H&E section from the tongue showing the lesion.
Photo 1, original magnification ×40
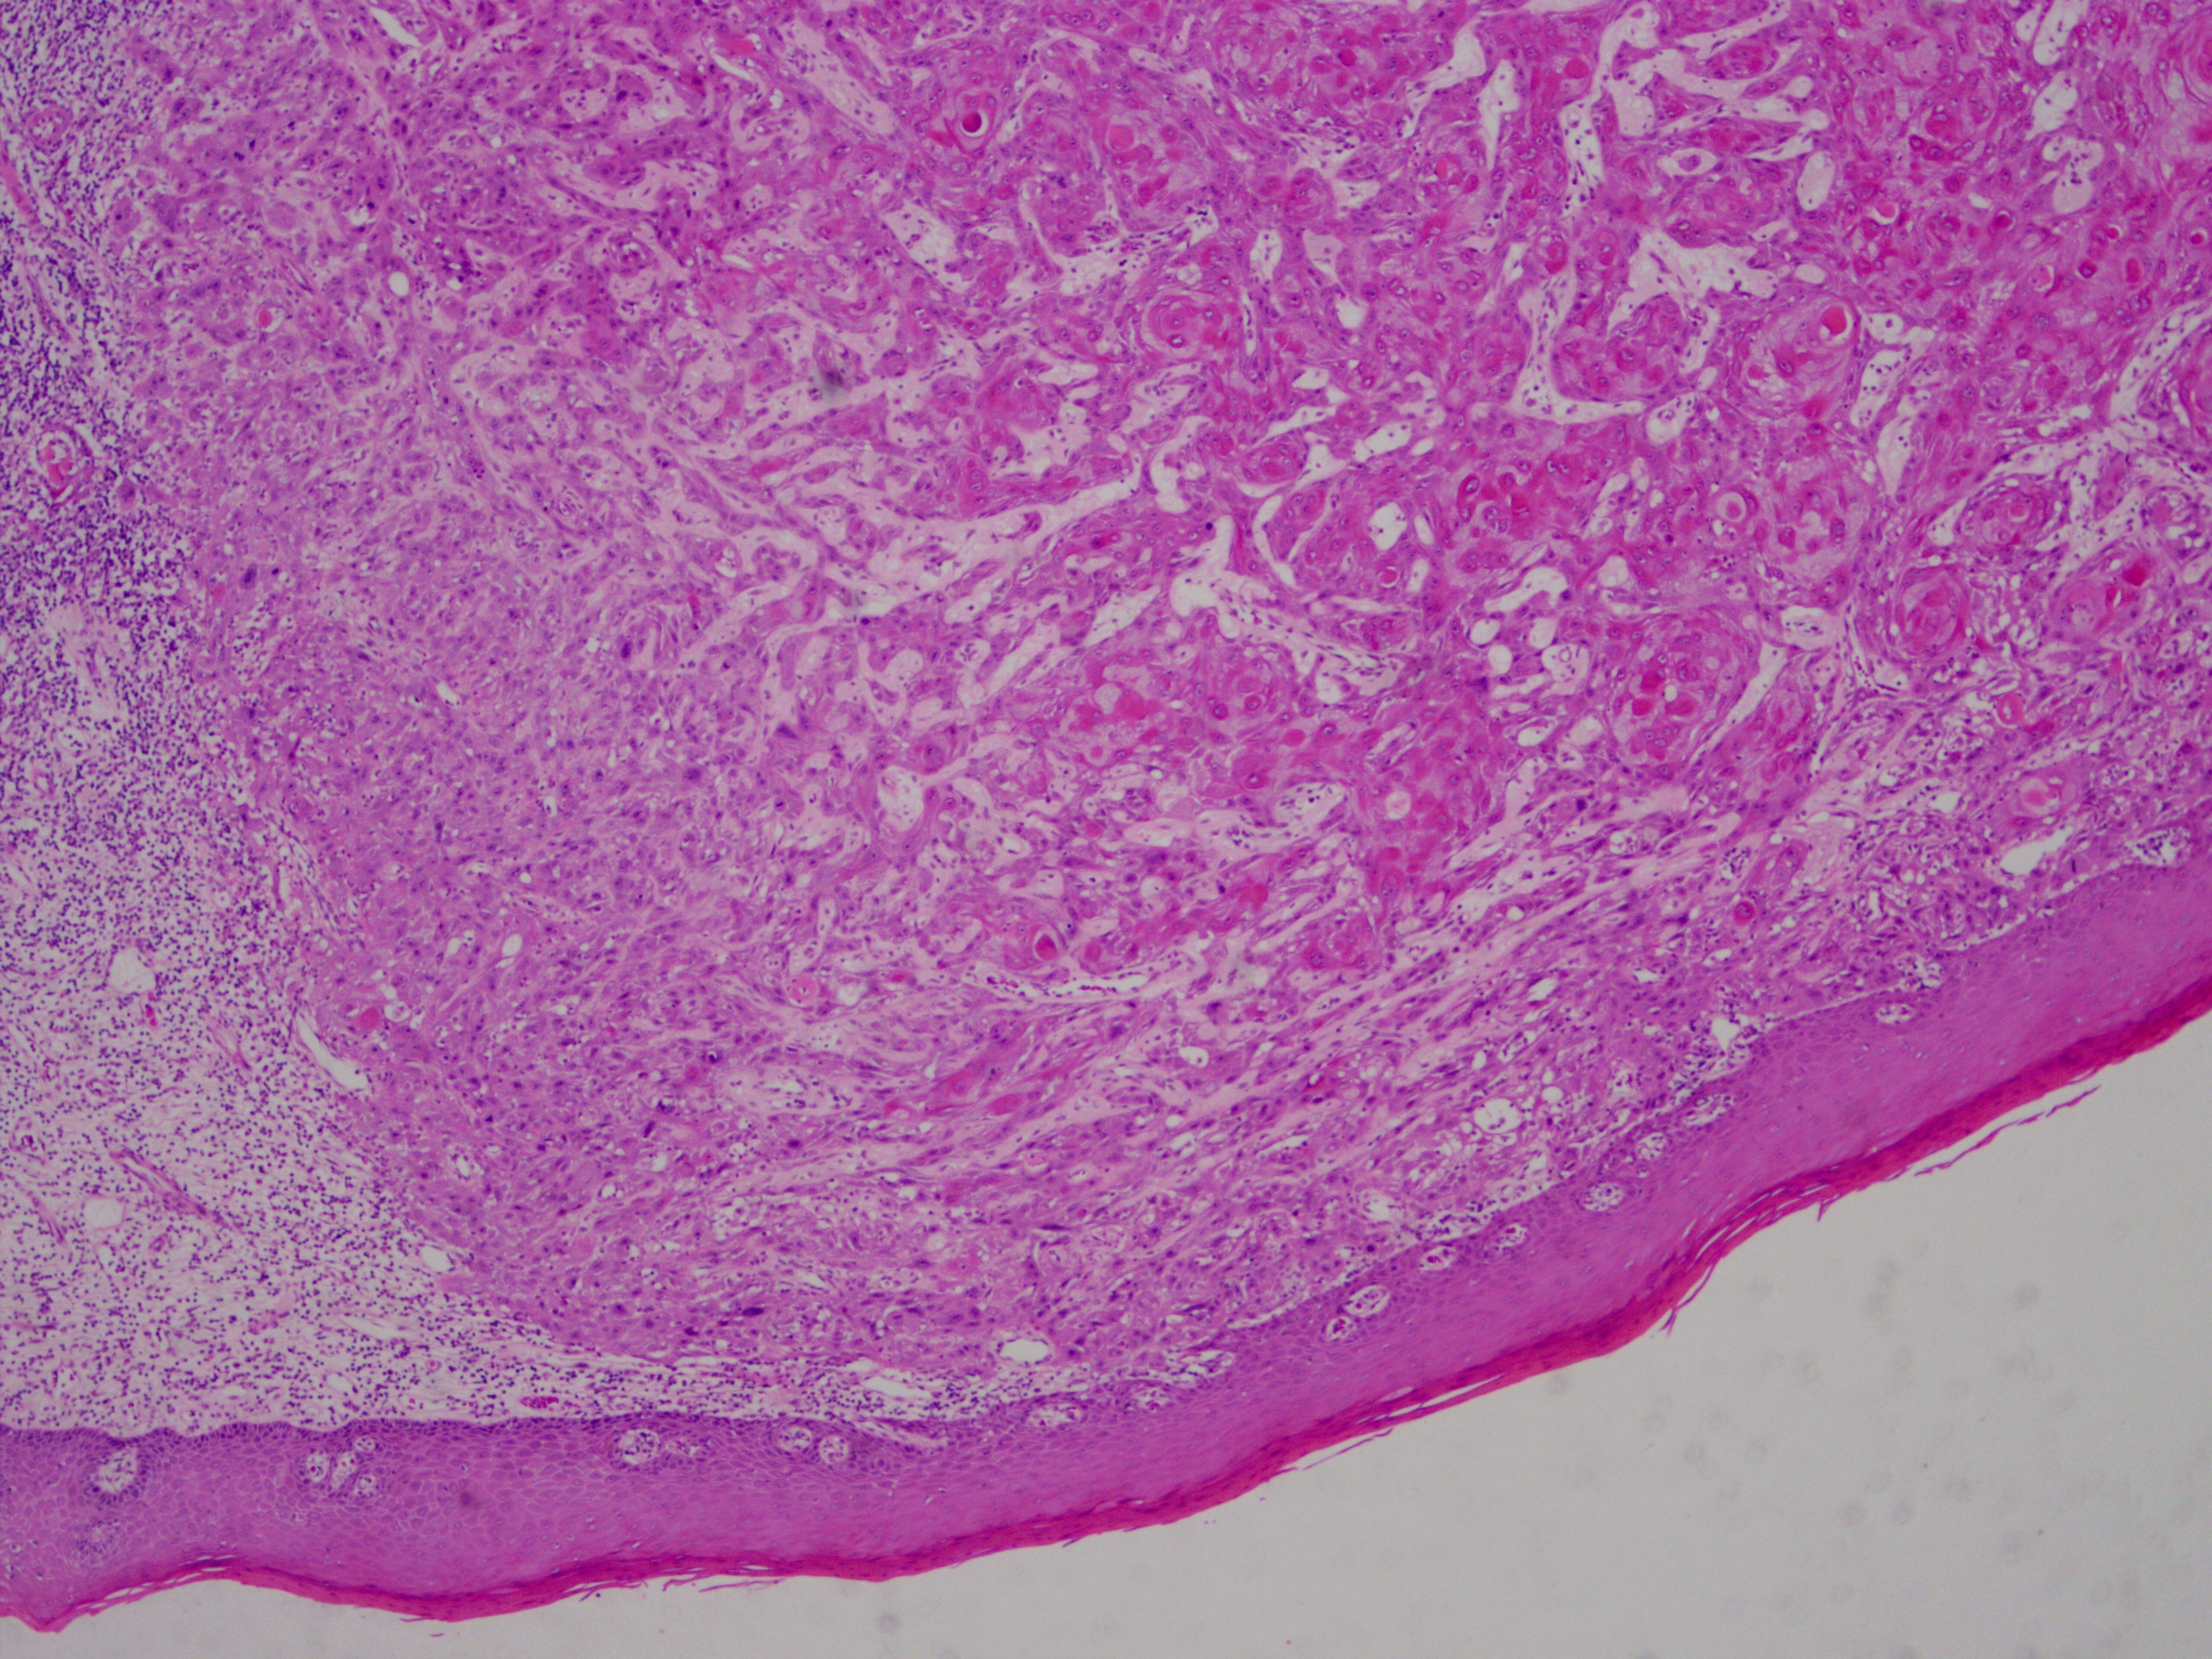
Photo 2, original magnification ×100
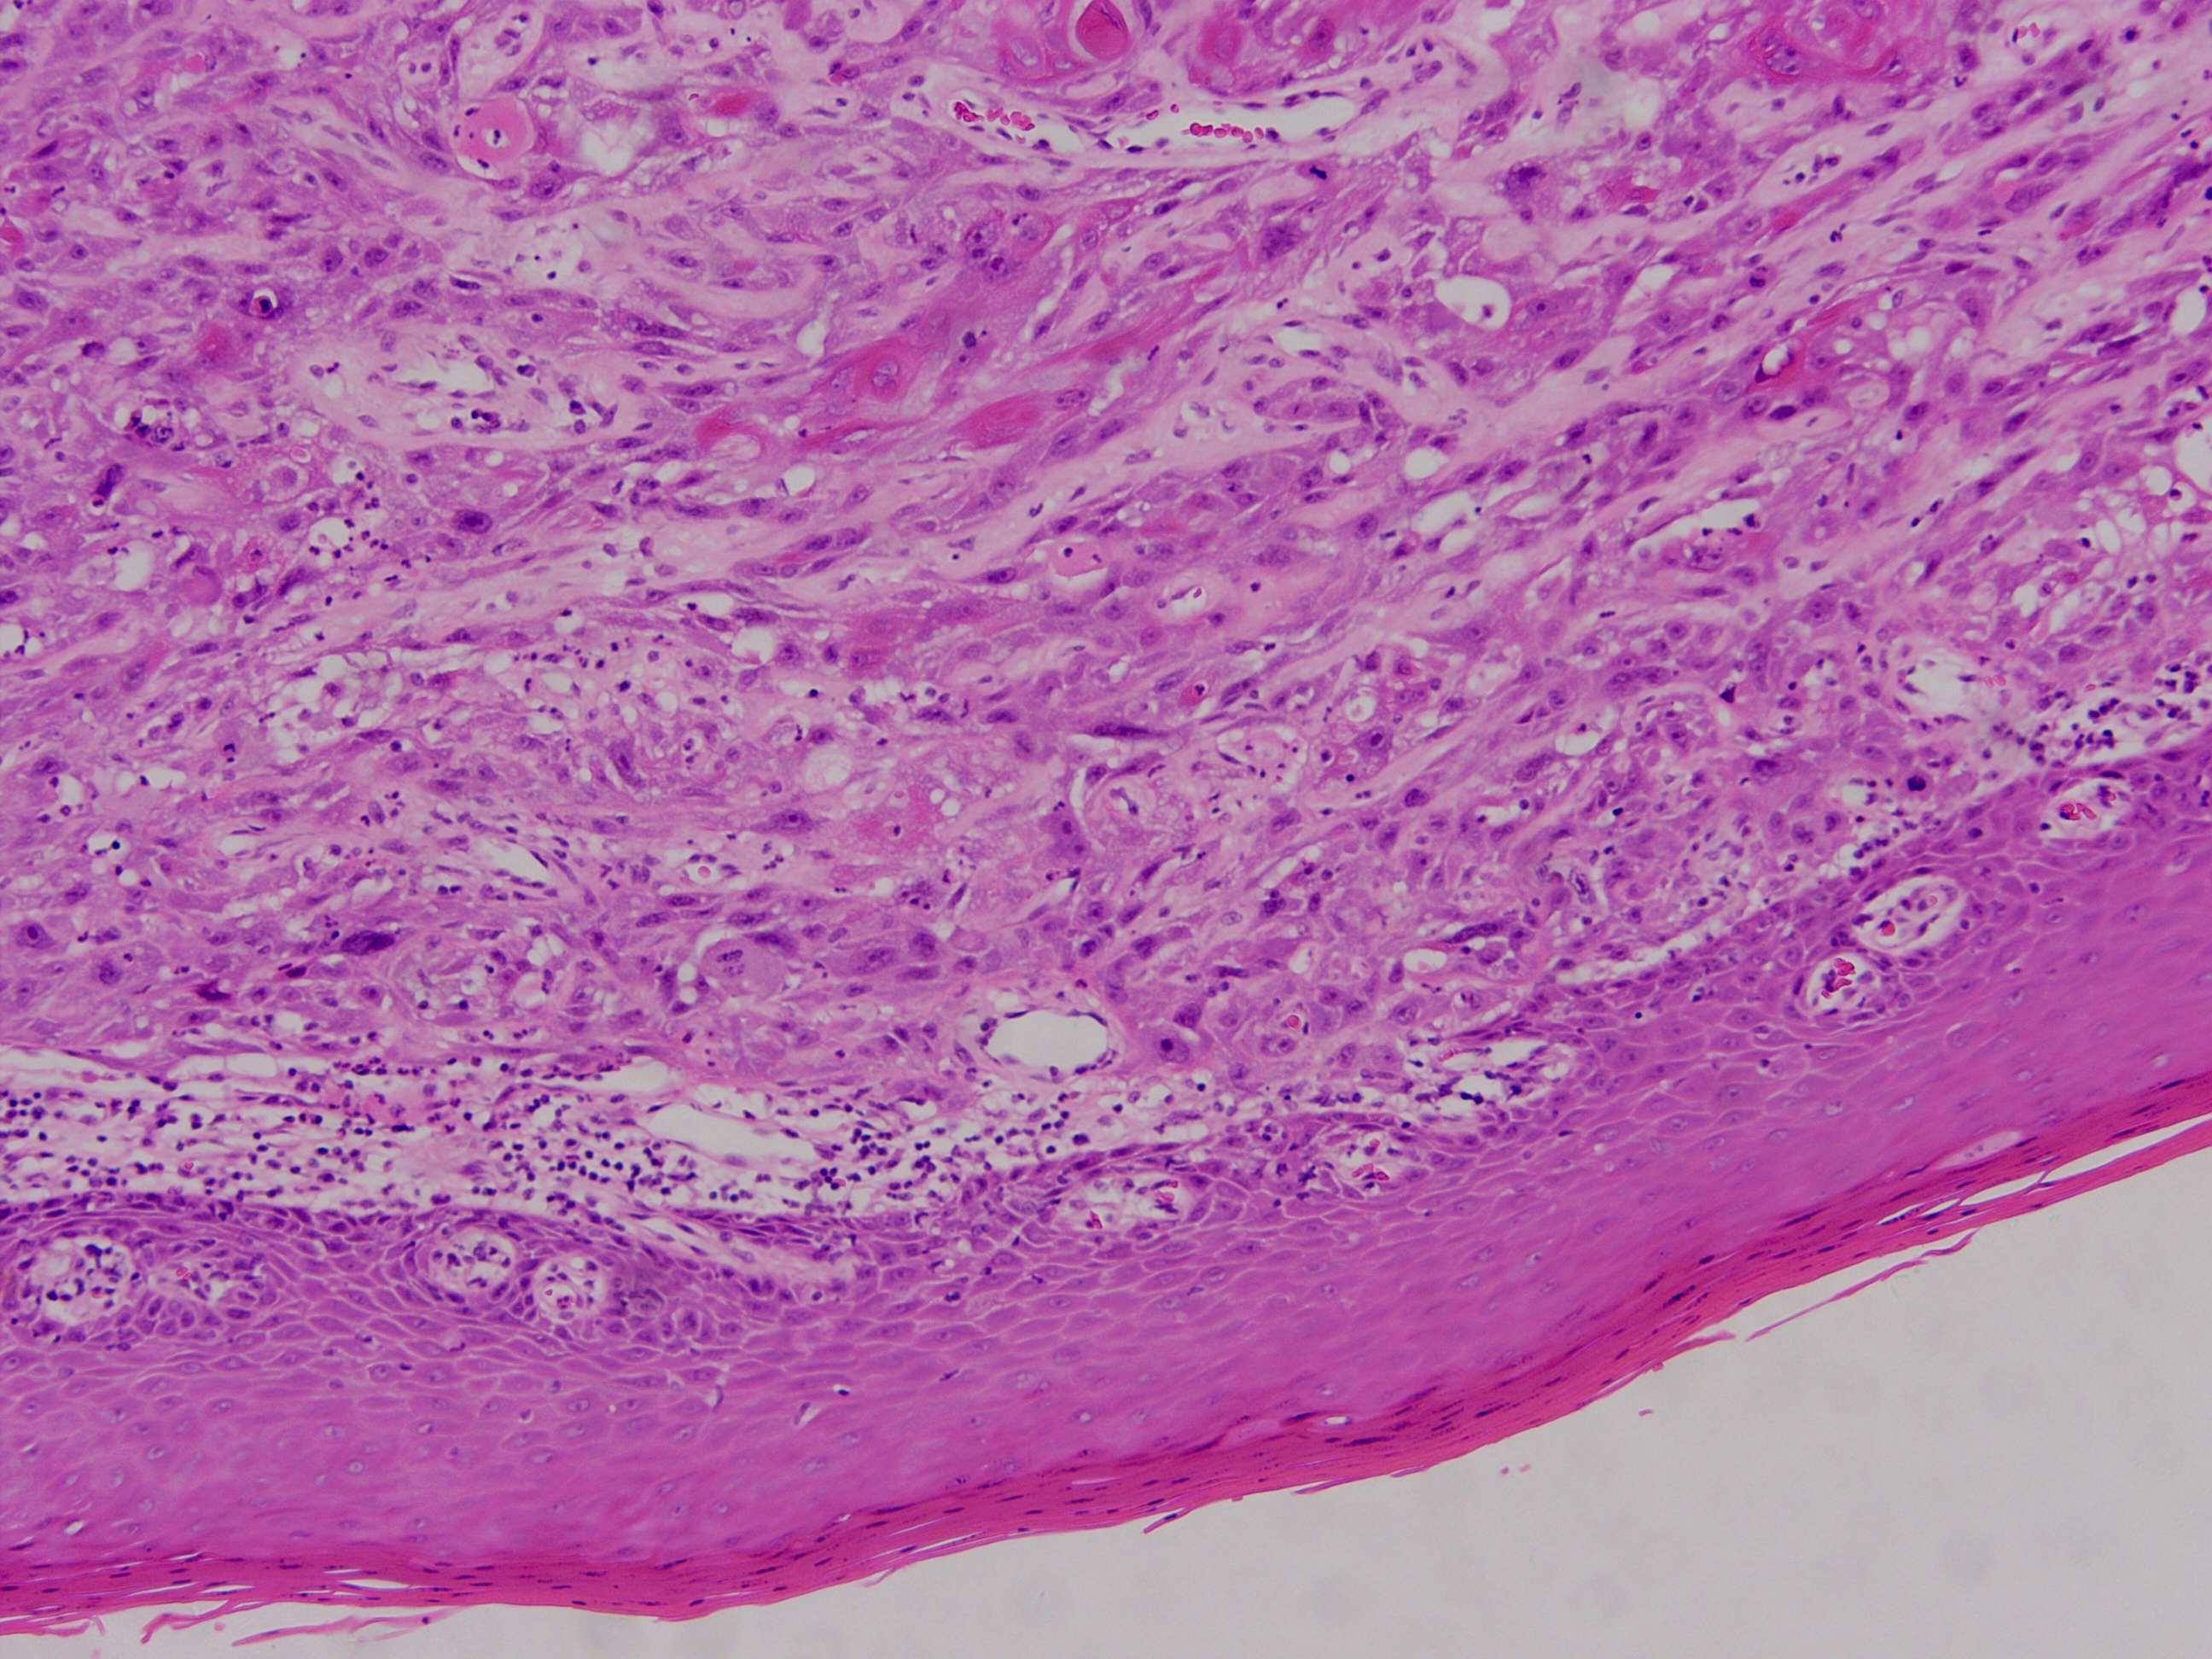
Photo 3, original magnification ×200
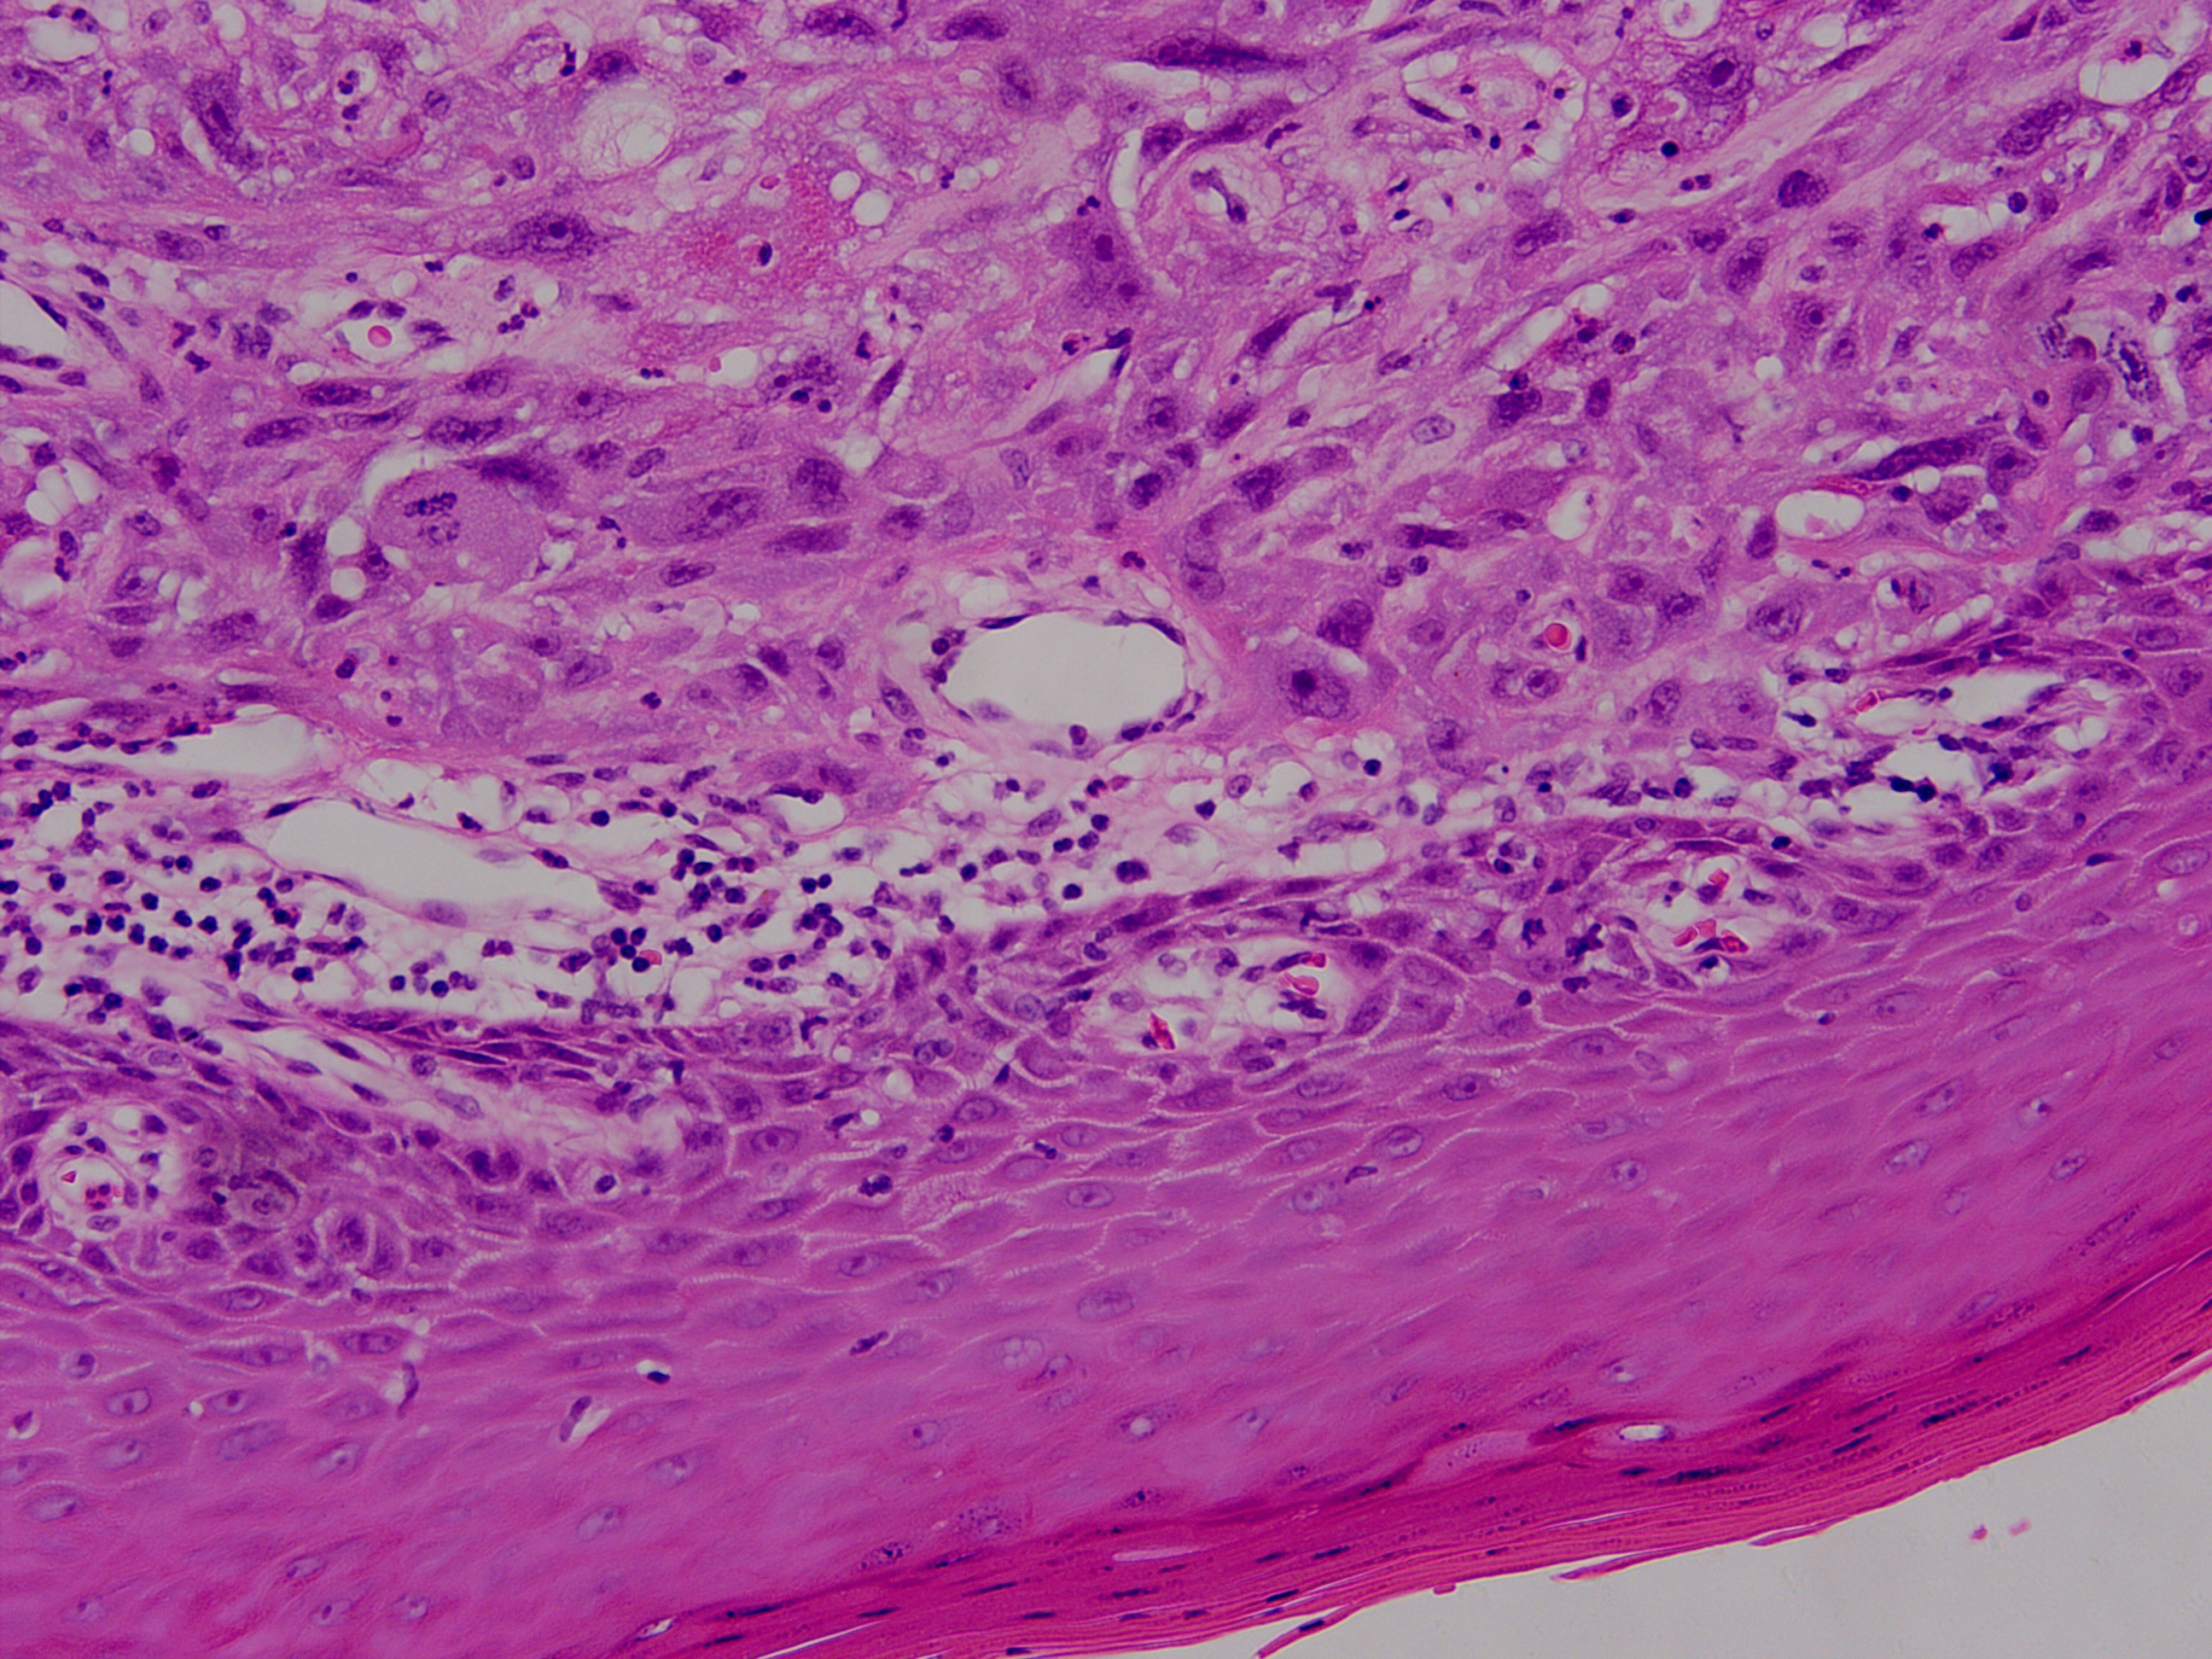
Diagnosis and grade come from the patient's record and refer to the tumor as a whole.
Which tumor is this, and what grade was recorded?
Oral squamous cell carcinoma, moderately differentiated.